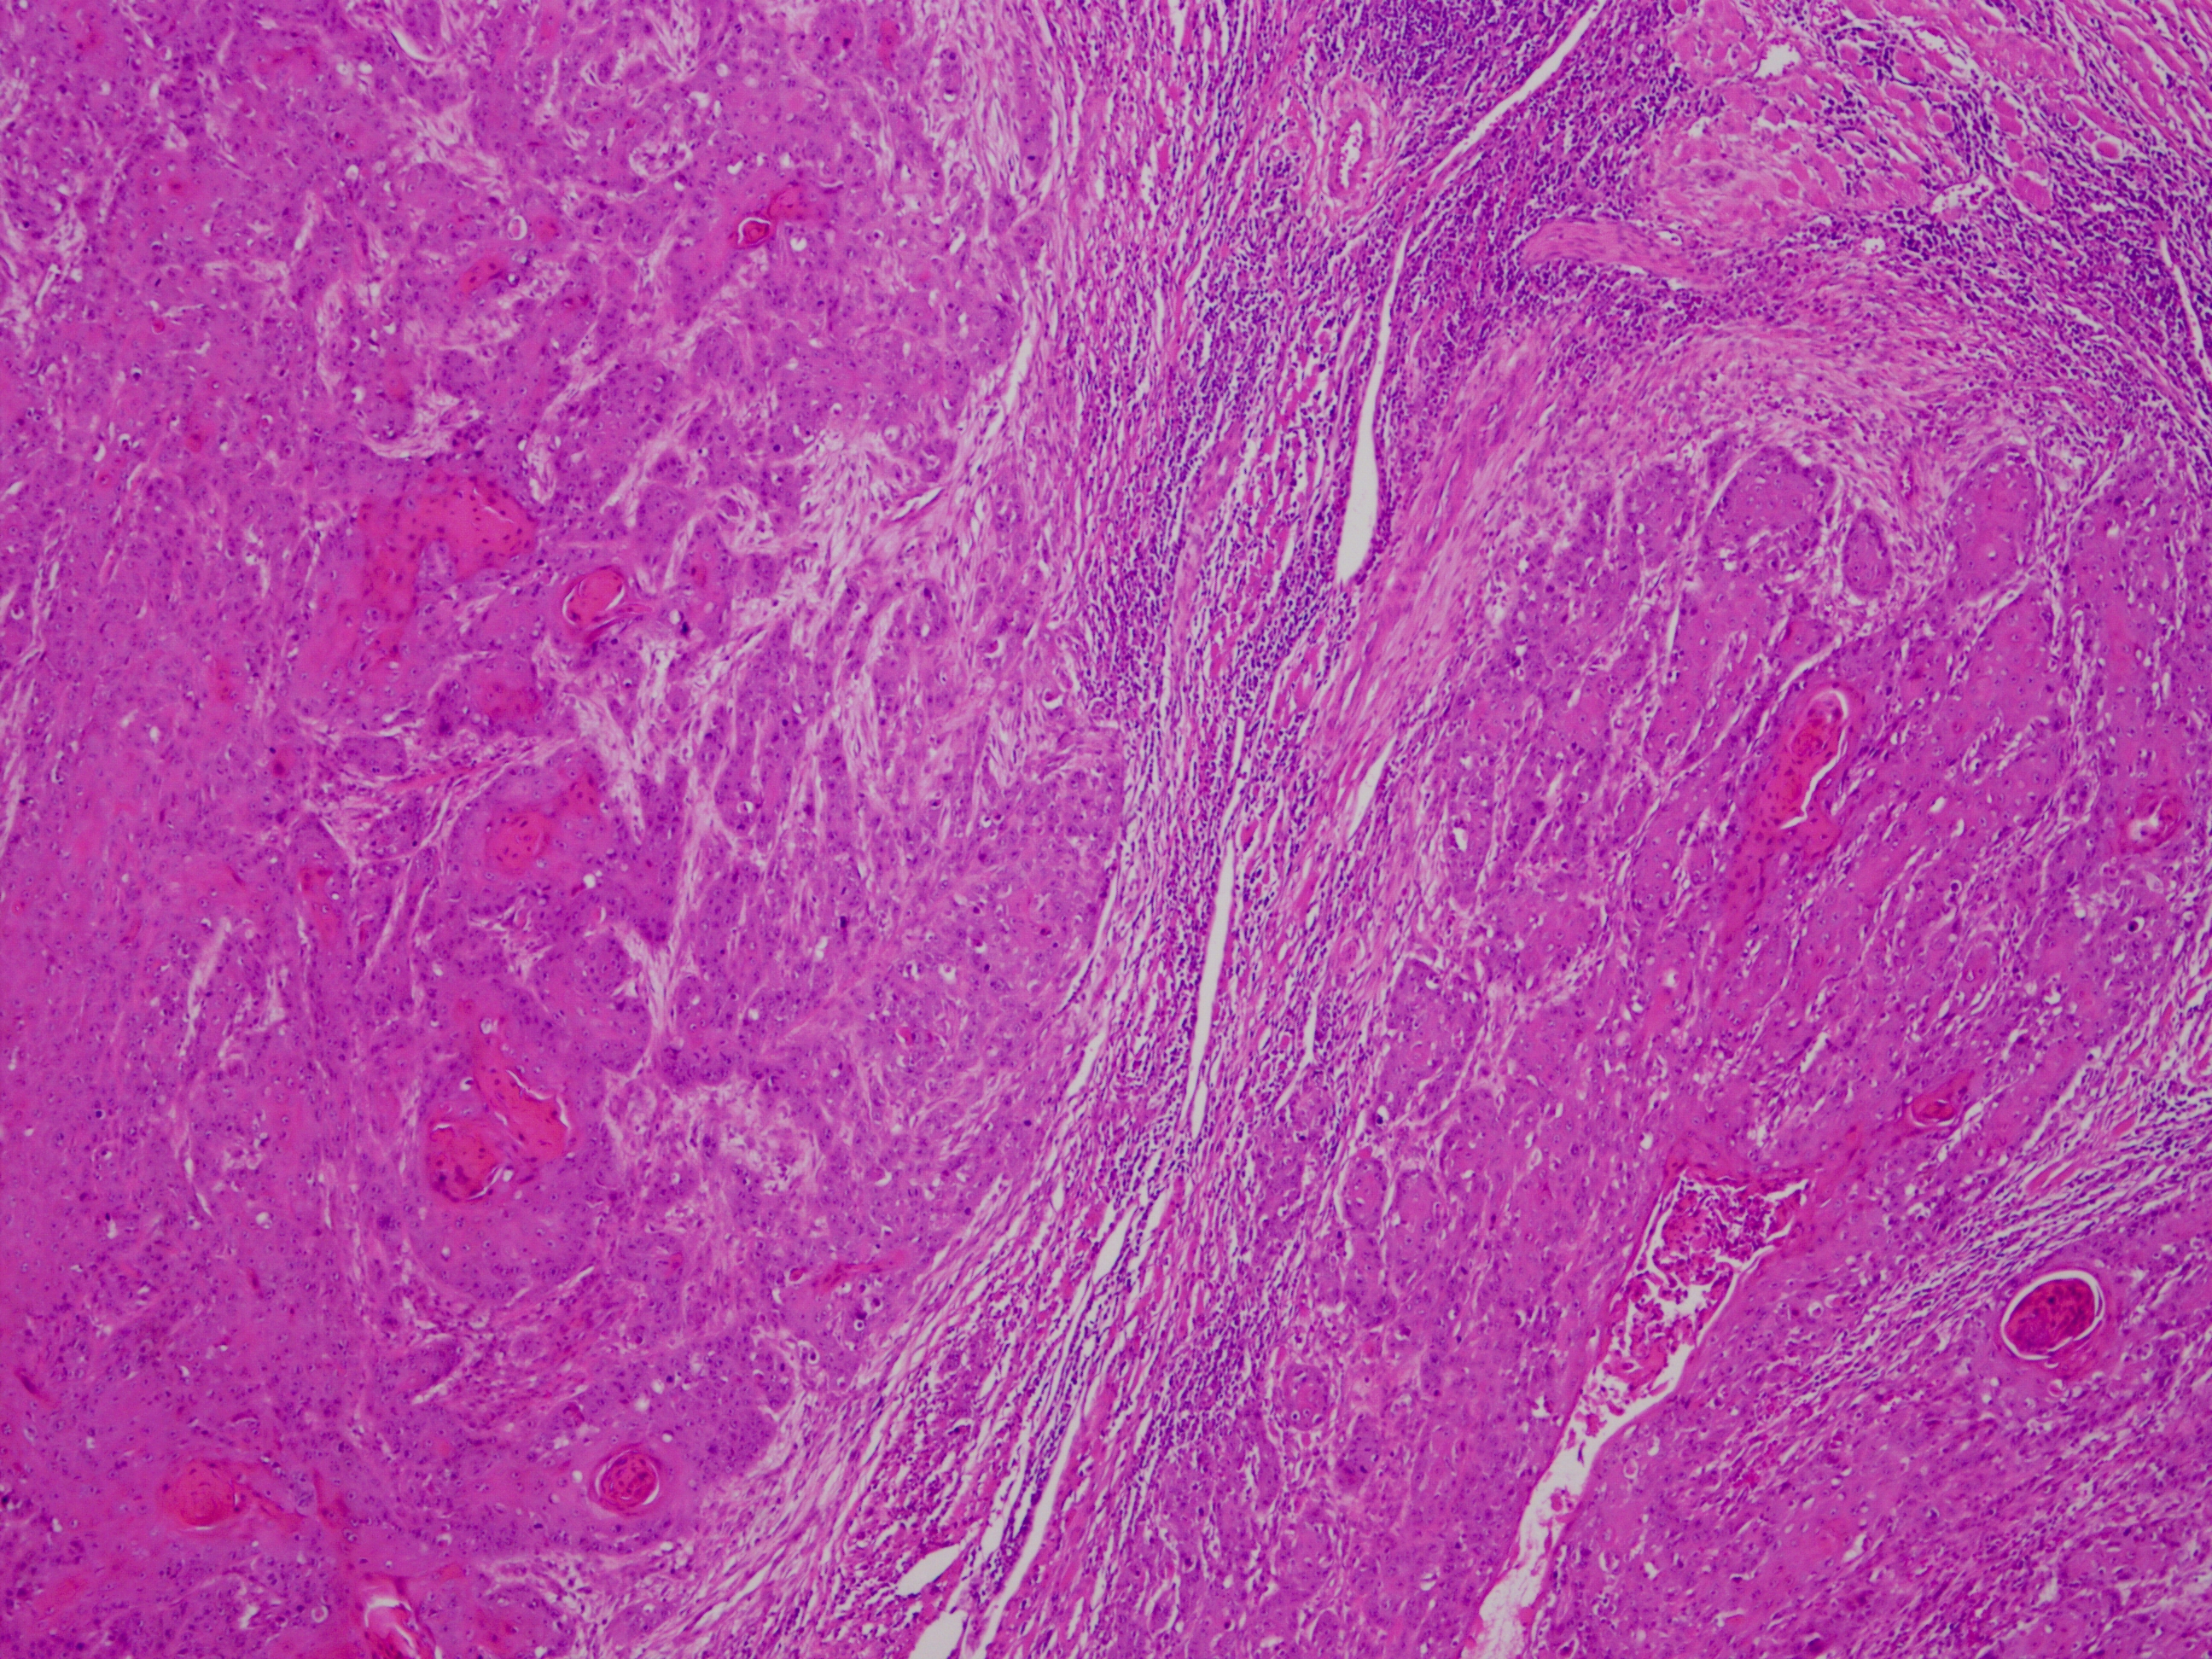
Image 1: H&E stain, original magnification x40.
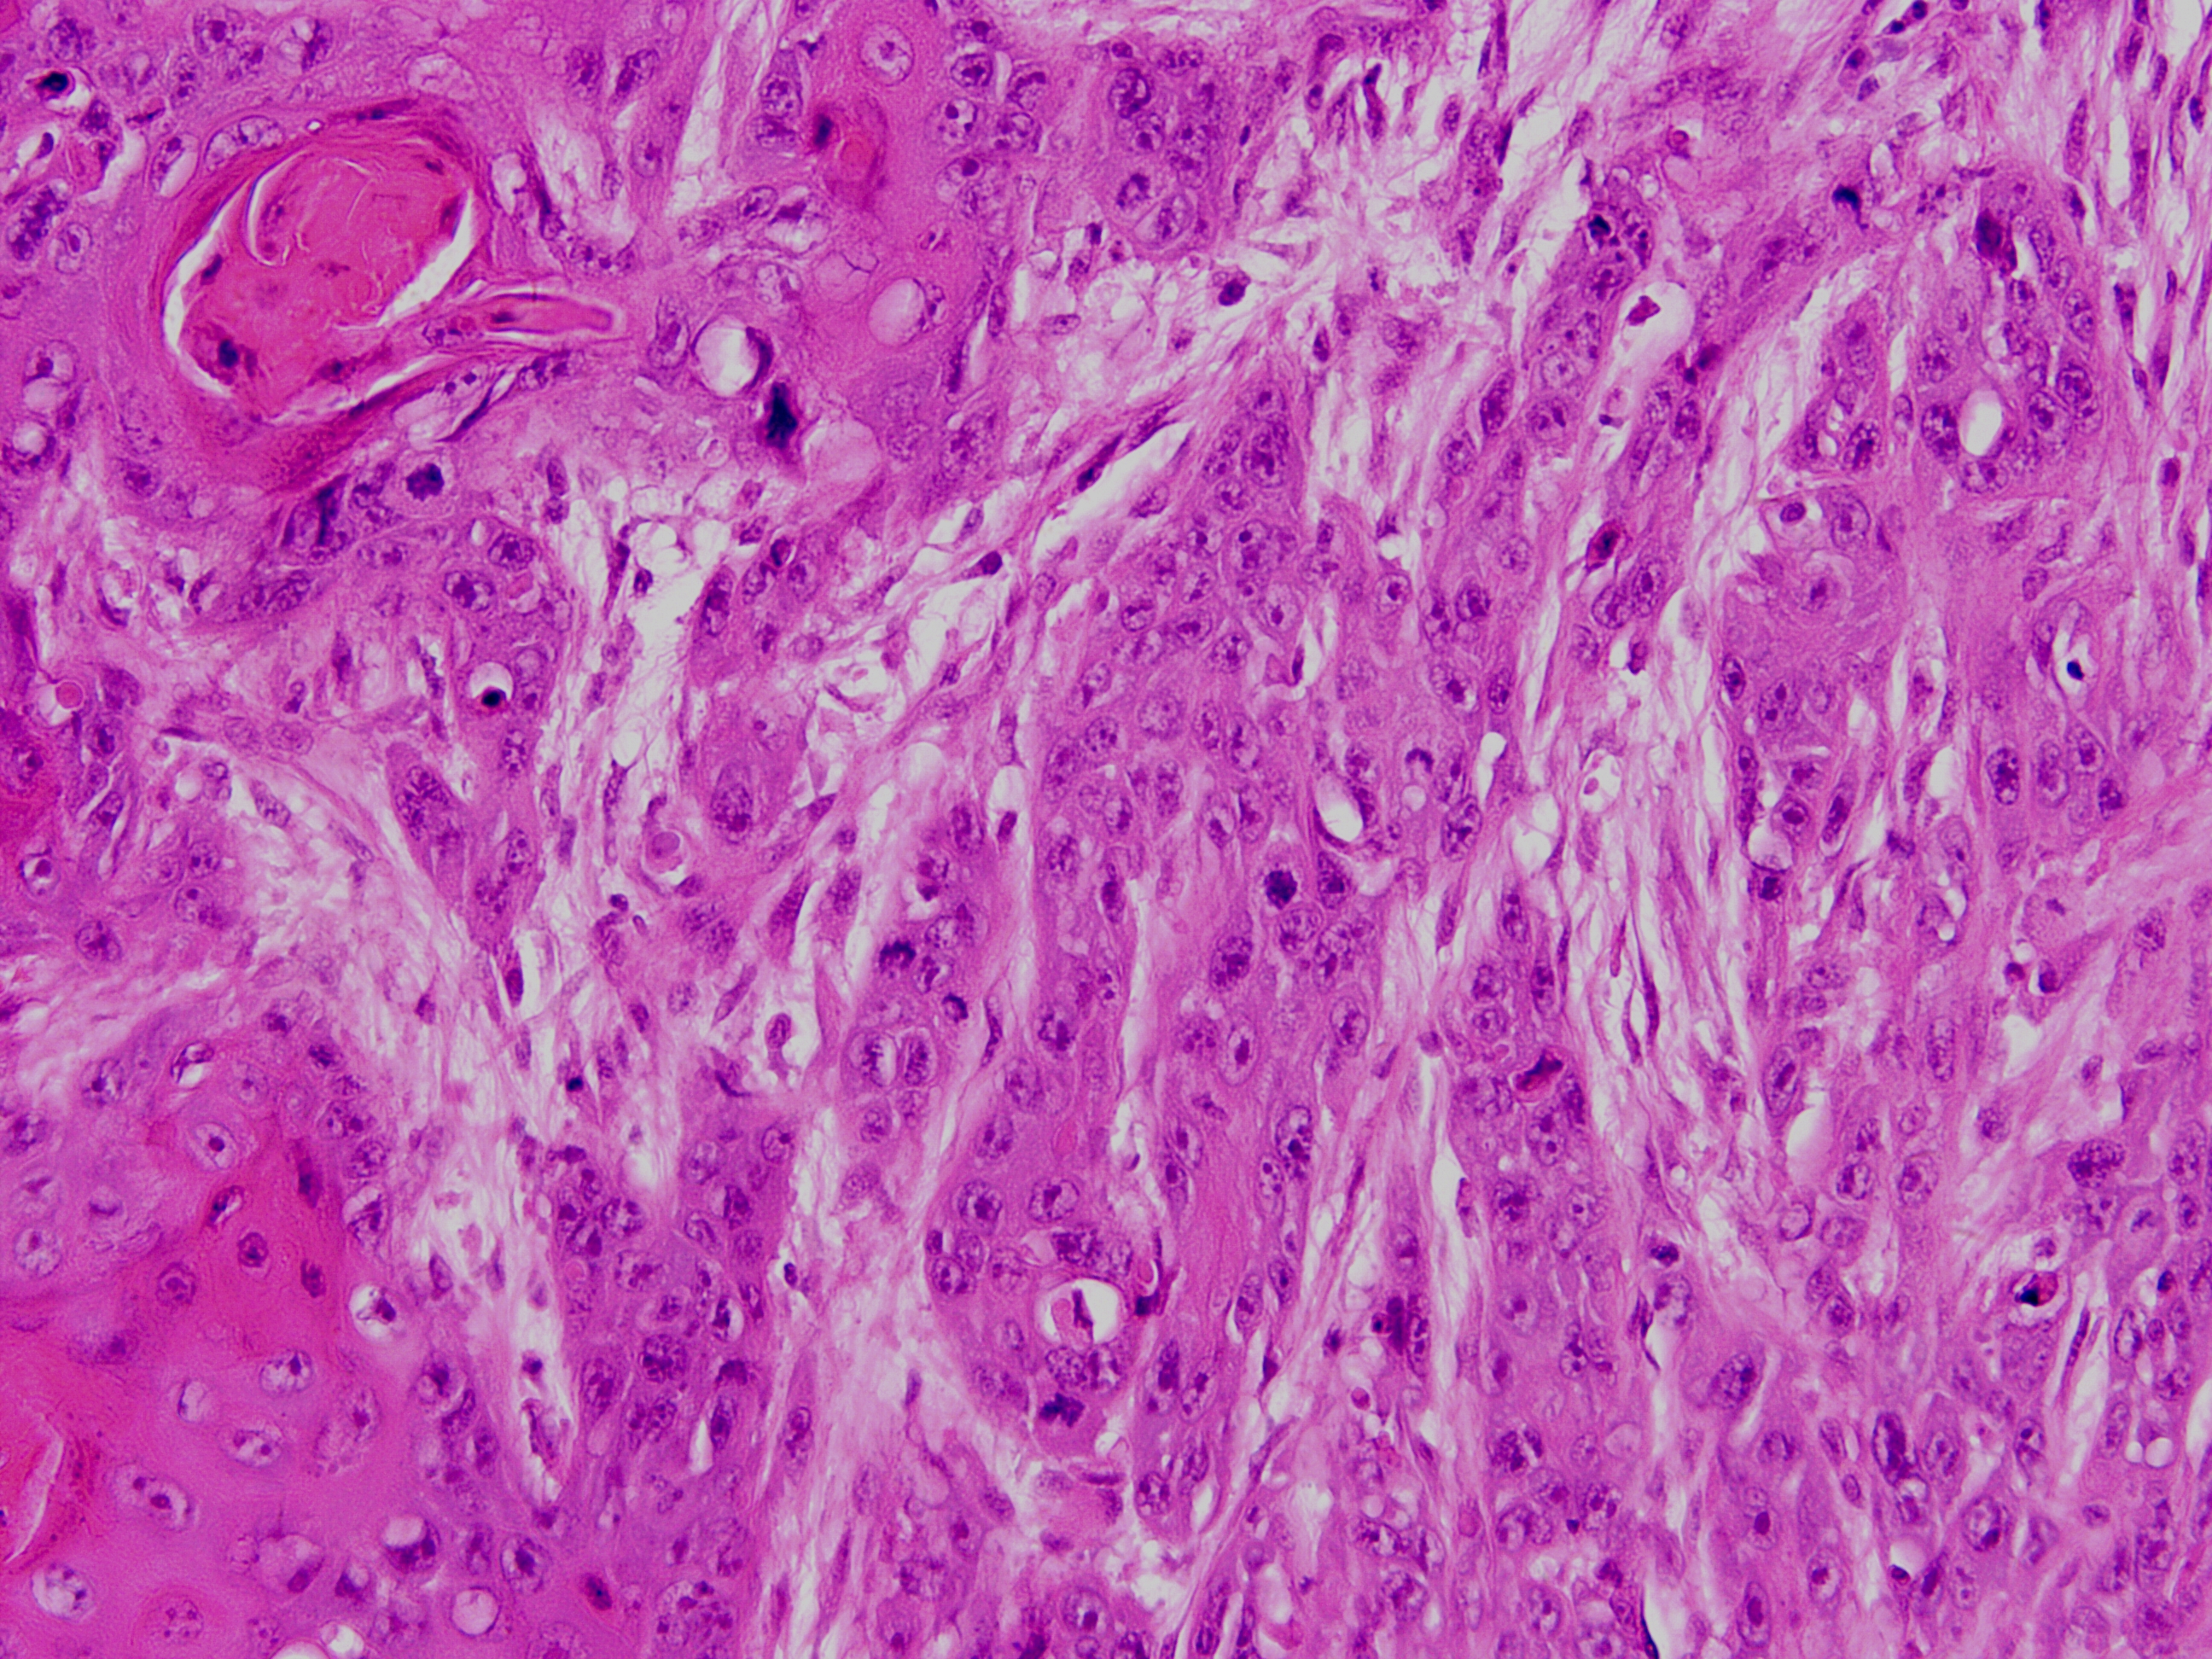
Image 2: H&E stain, original magnification x200.
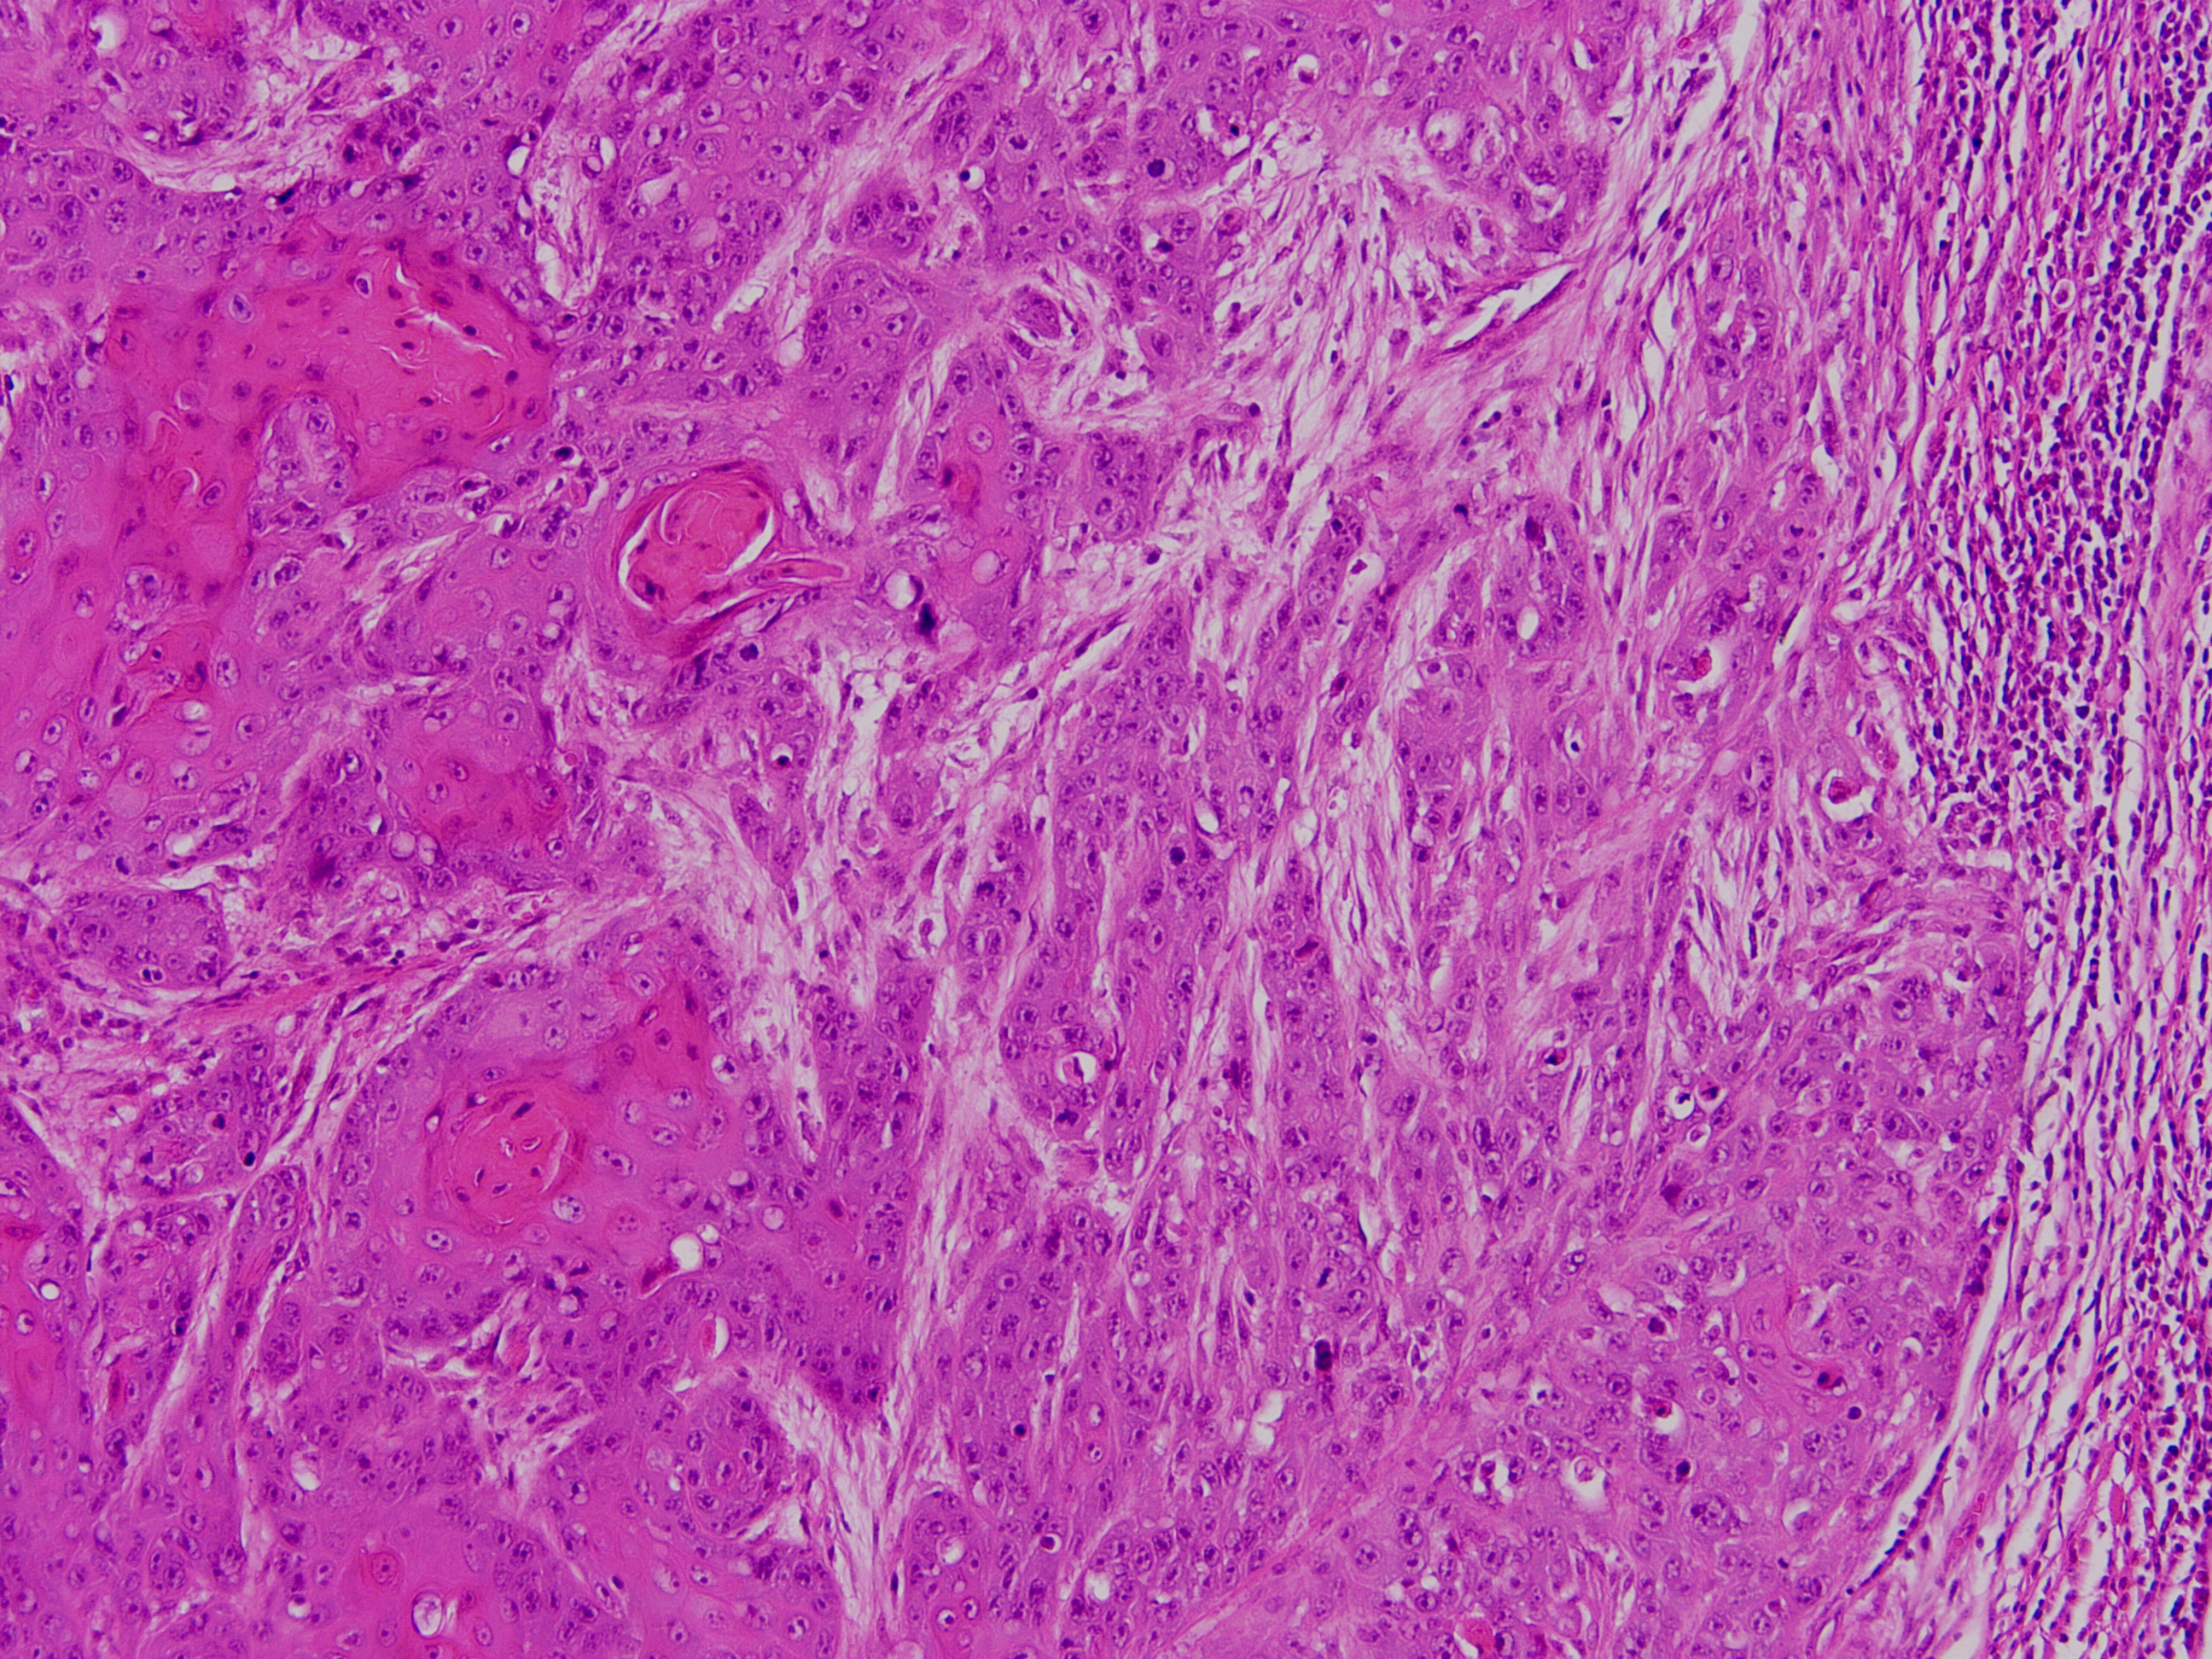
Image 3: H&E stain, original magnification x100.
Three microscope photos: a lesion removed from the buccal mucosa, stained with H&E, showing the core of the tumor.
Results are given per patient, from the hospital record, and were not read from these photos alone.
The recorded diagnosis is moderately differentiated oral squamous cell carcinoma. The record also documents metastasis to head and neck lymph nodes. There is no record of perineural invasion or vascular invasion. The record gives the surgical margin as negative.